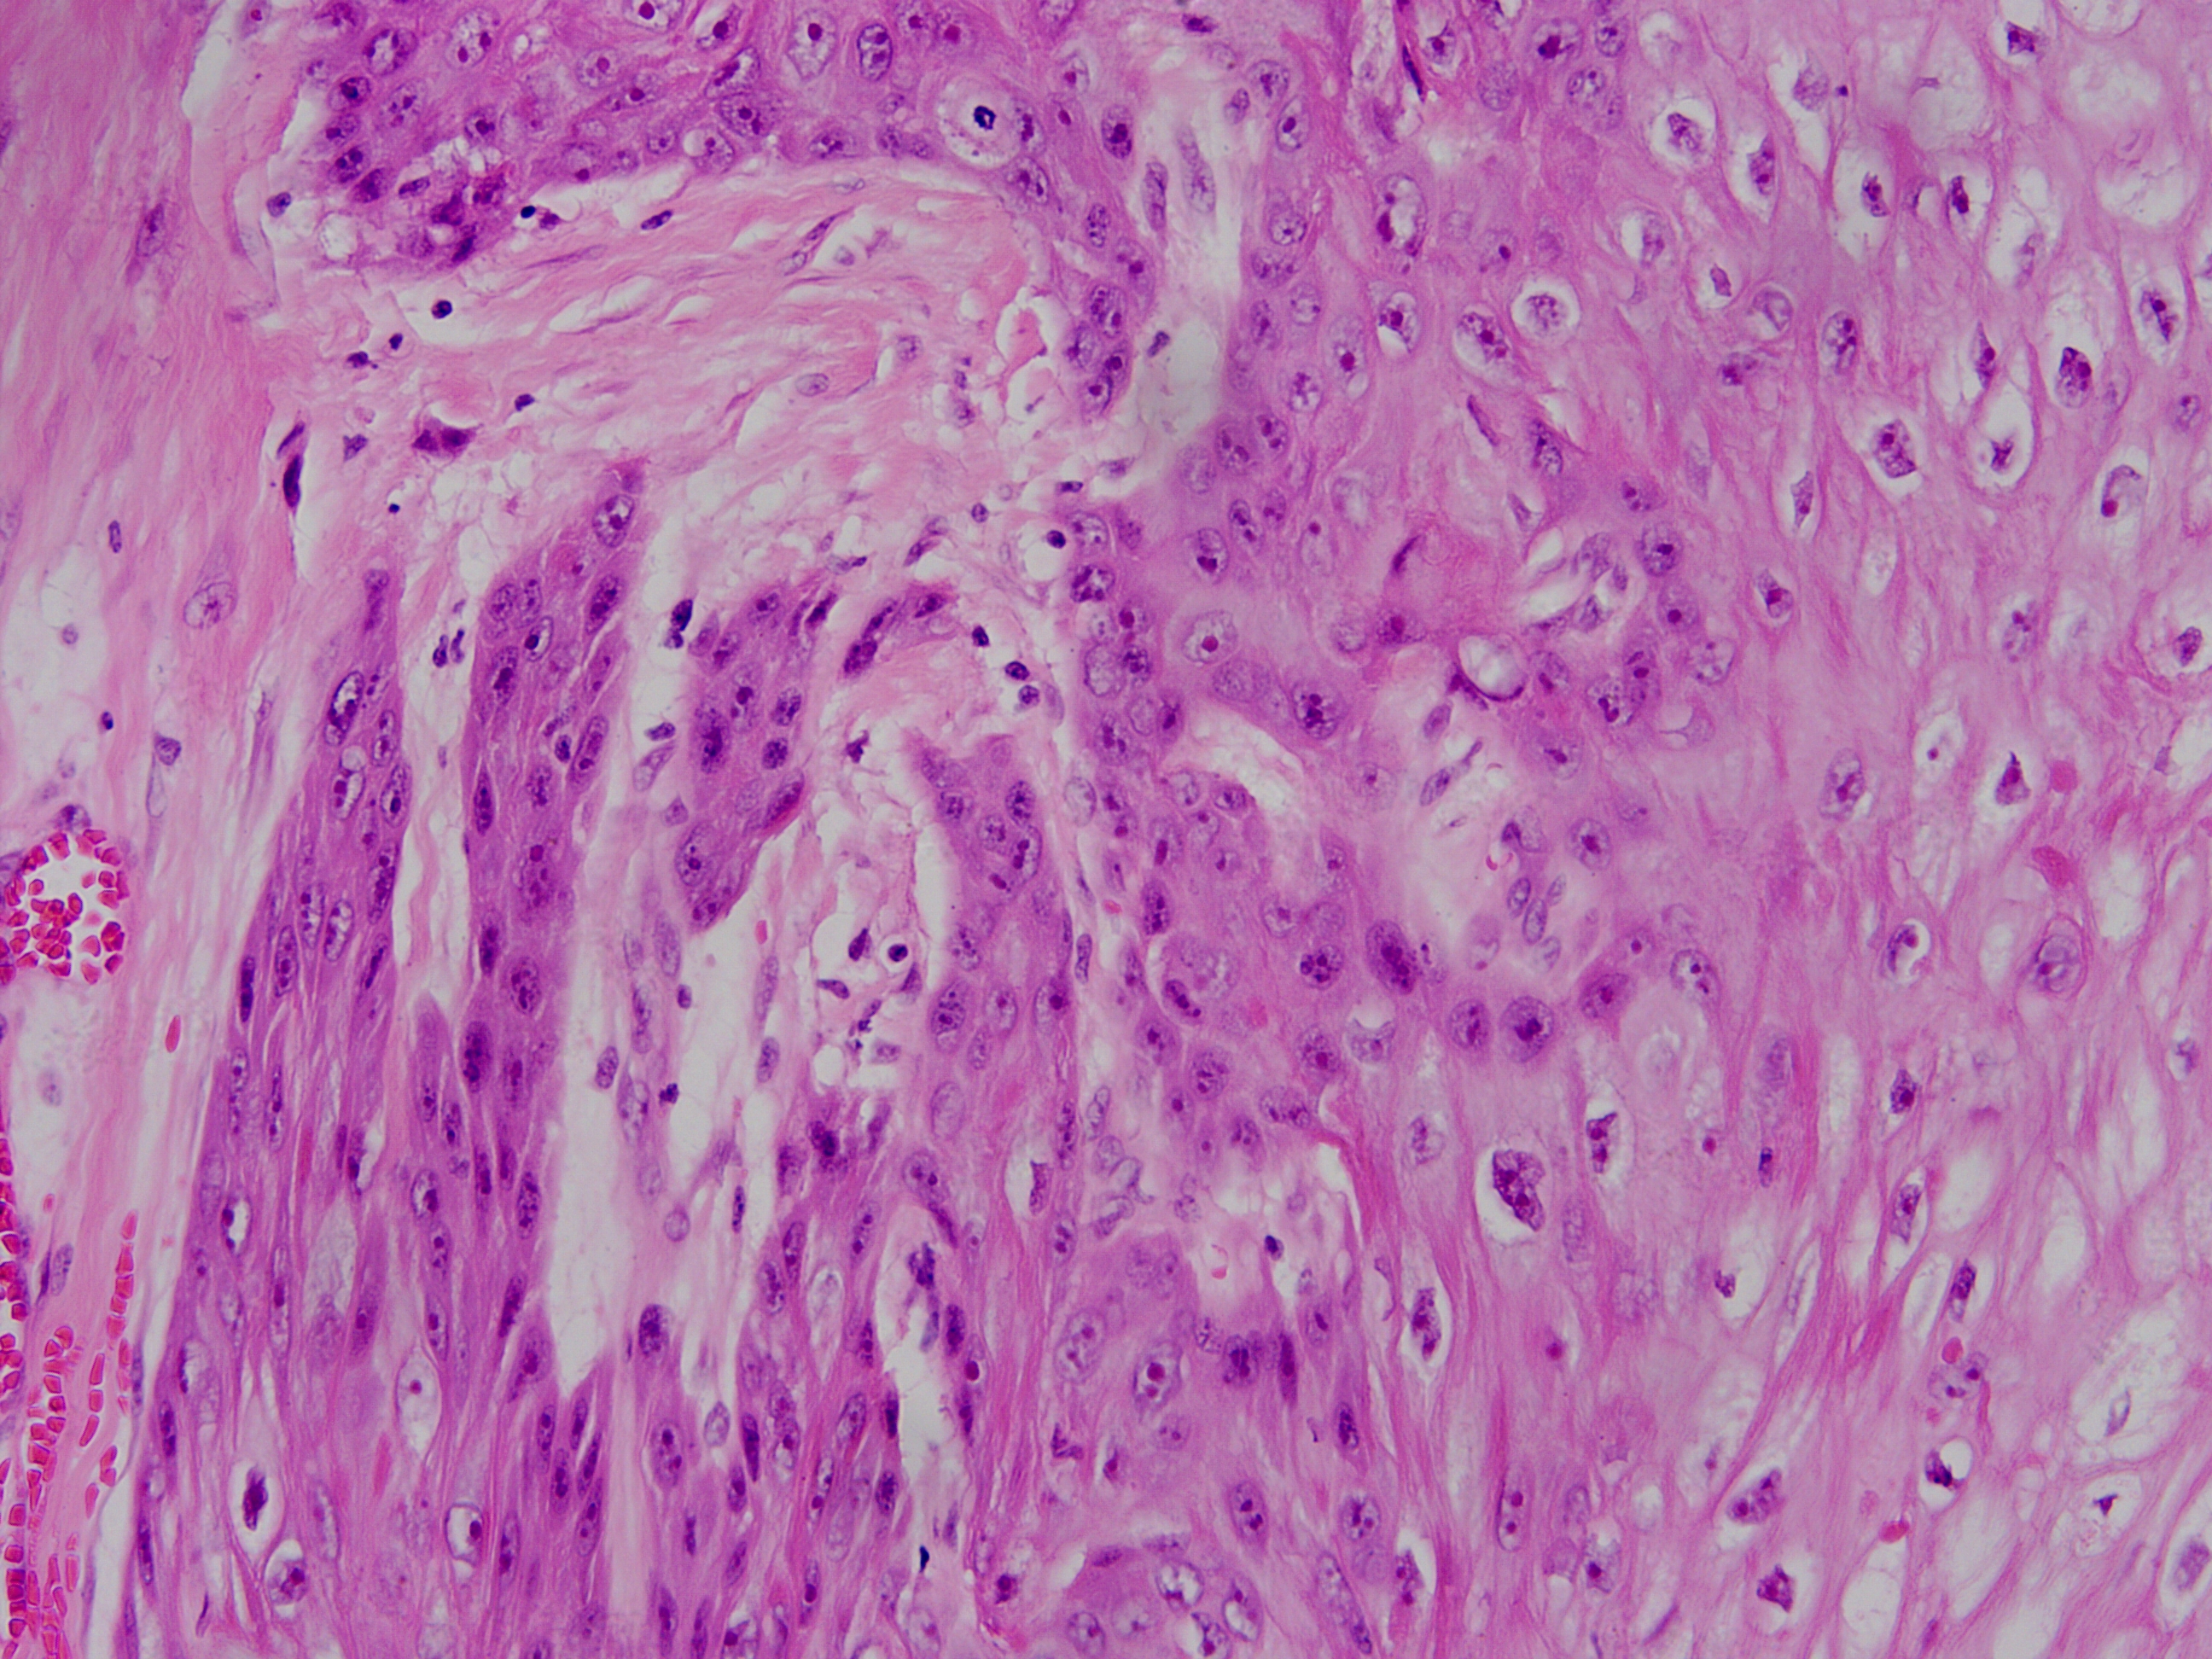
Image 1: H&E stain, 20× objective.
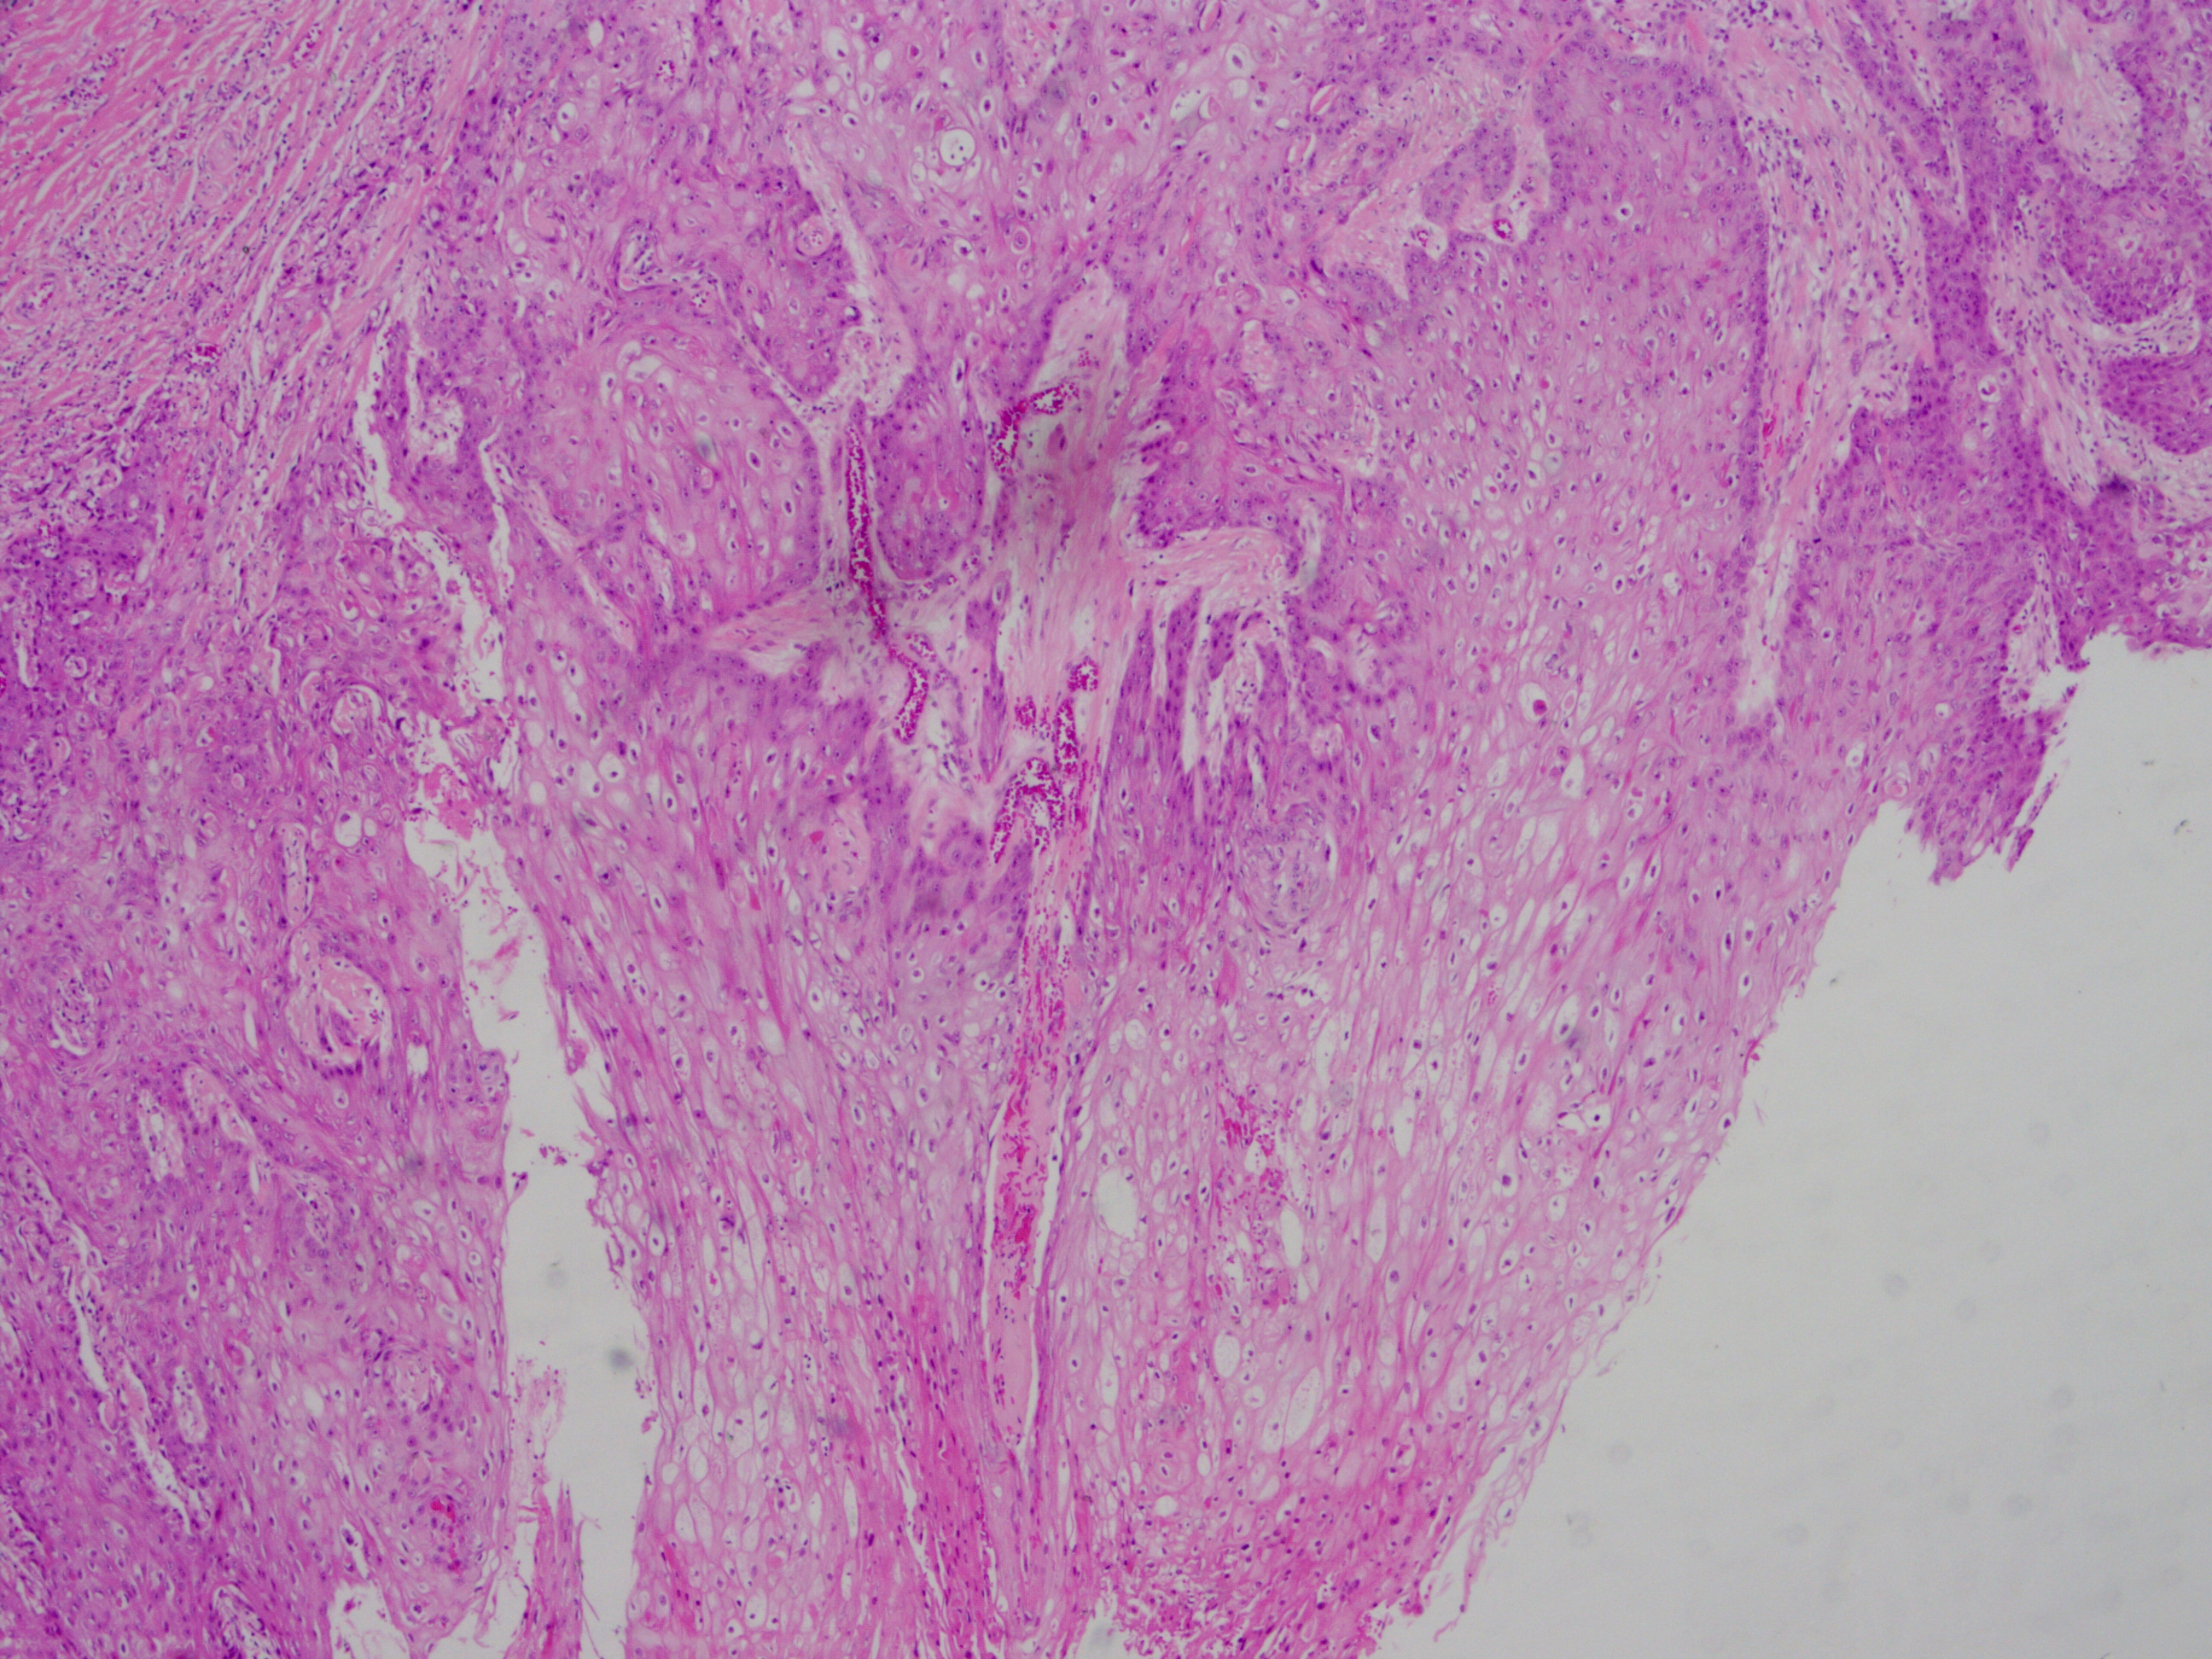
Image 2: H&E stain, 4× objective.
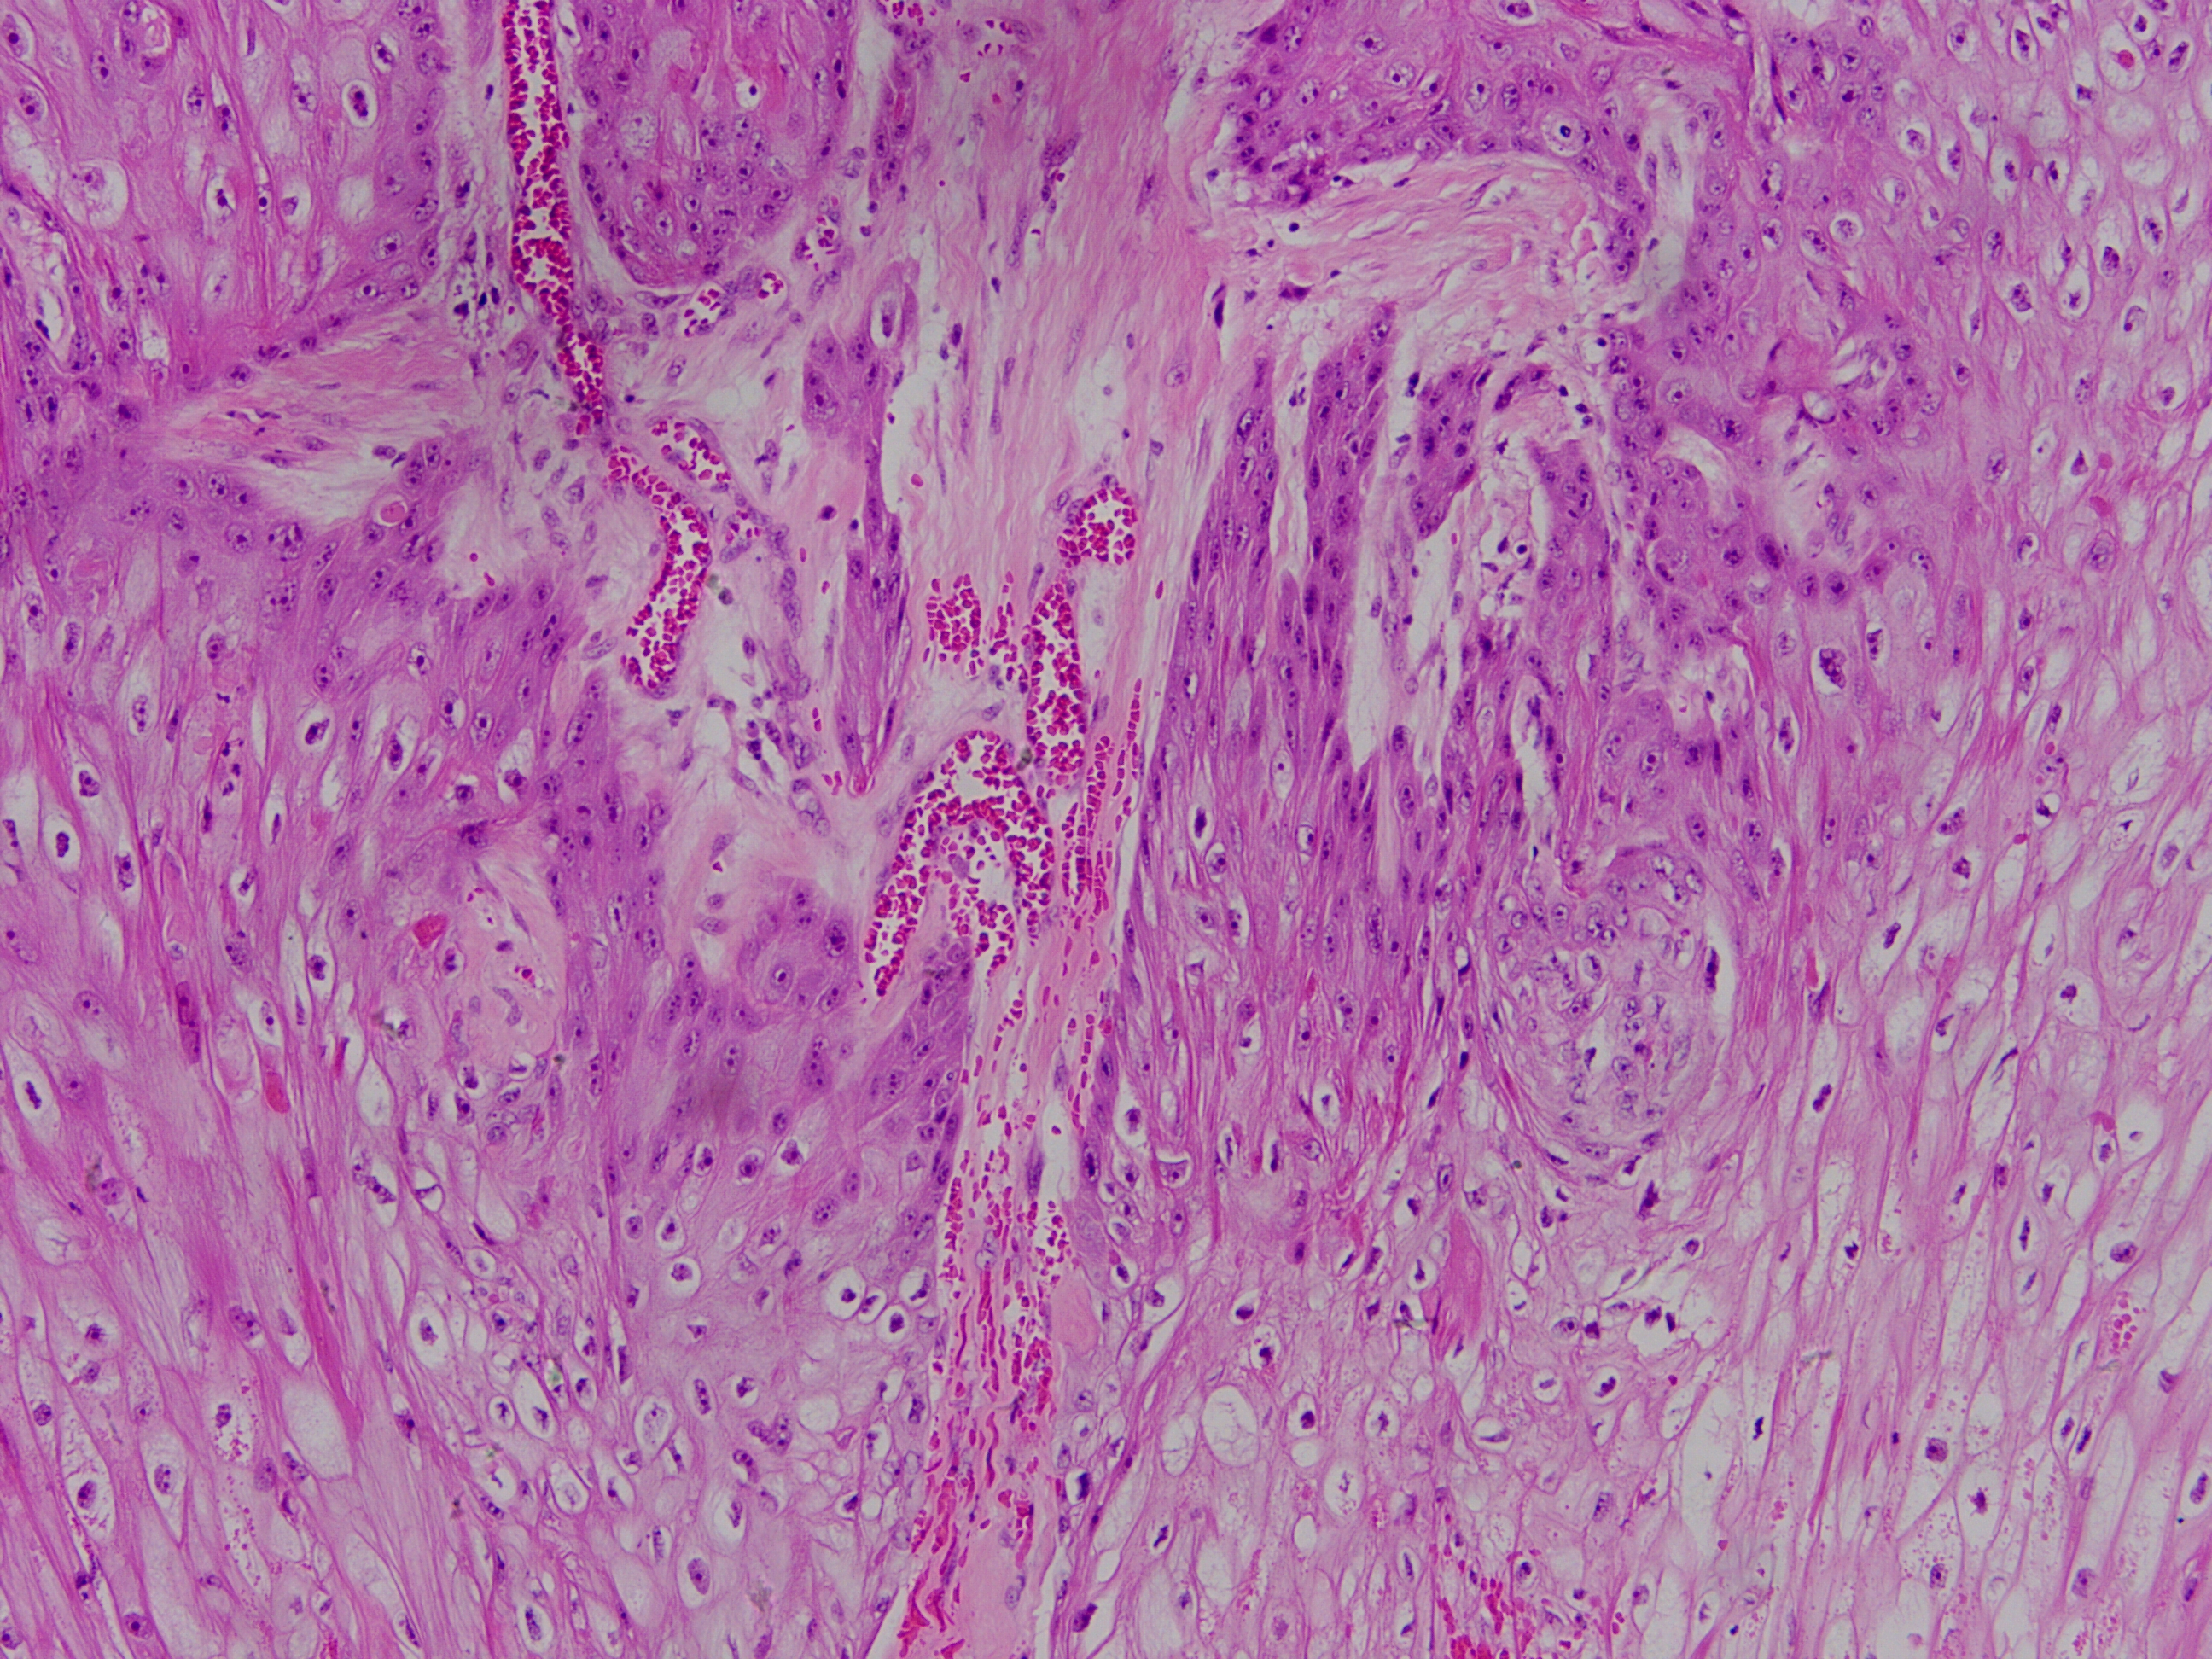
Image 3: H&E stain, 10× objective.
Three microscope photos: a lesion removed from the gingiva or jaw, stained with H&E, showing the center of the lesion.
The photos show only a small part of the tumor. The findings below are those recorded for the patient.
Diagnosis: oral squamous cell carcinoma
Histologic grade: moderately differentiated
Perineural invasion (PNI): not recorded
Intravascular tumor emboli: not recorded
Metastasis to head and neck lymph nodes: recorded
Surgical margin: clear of tumor